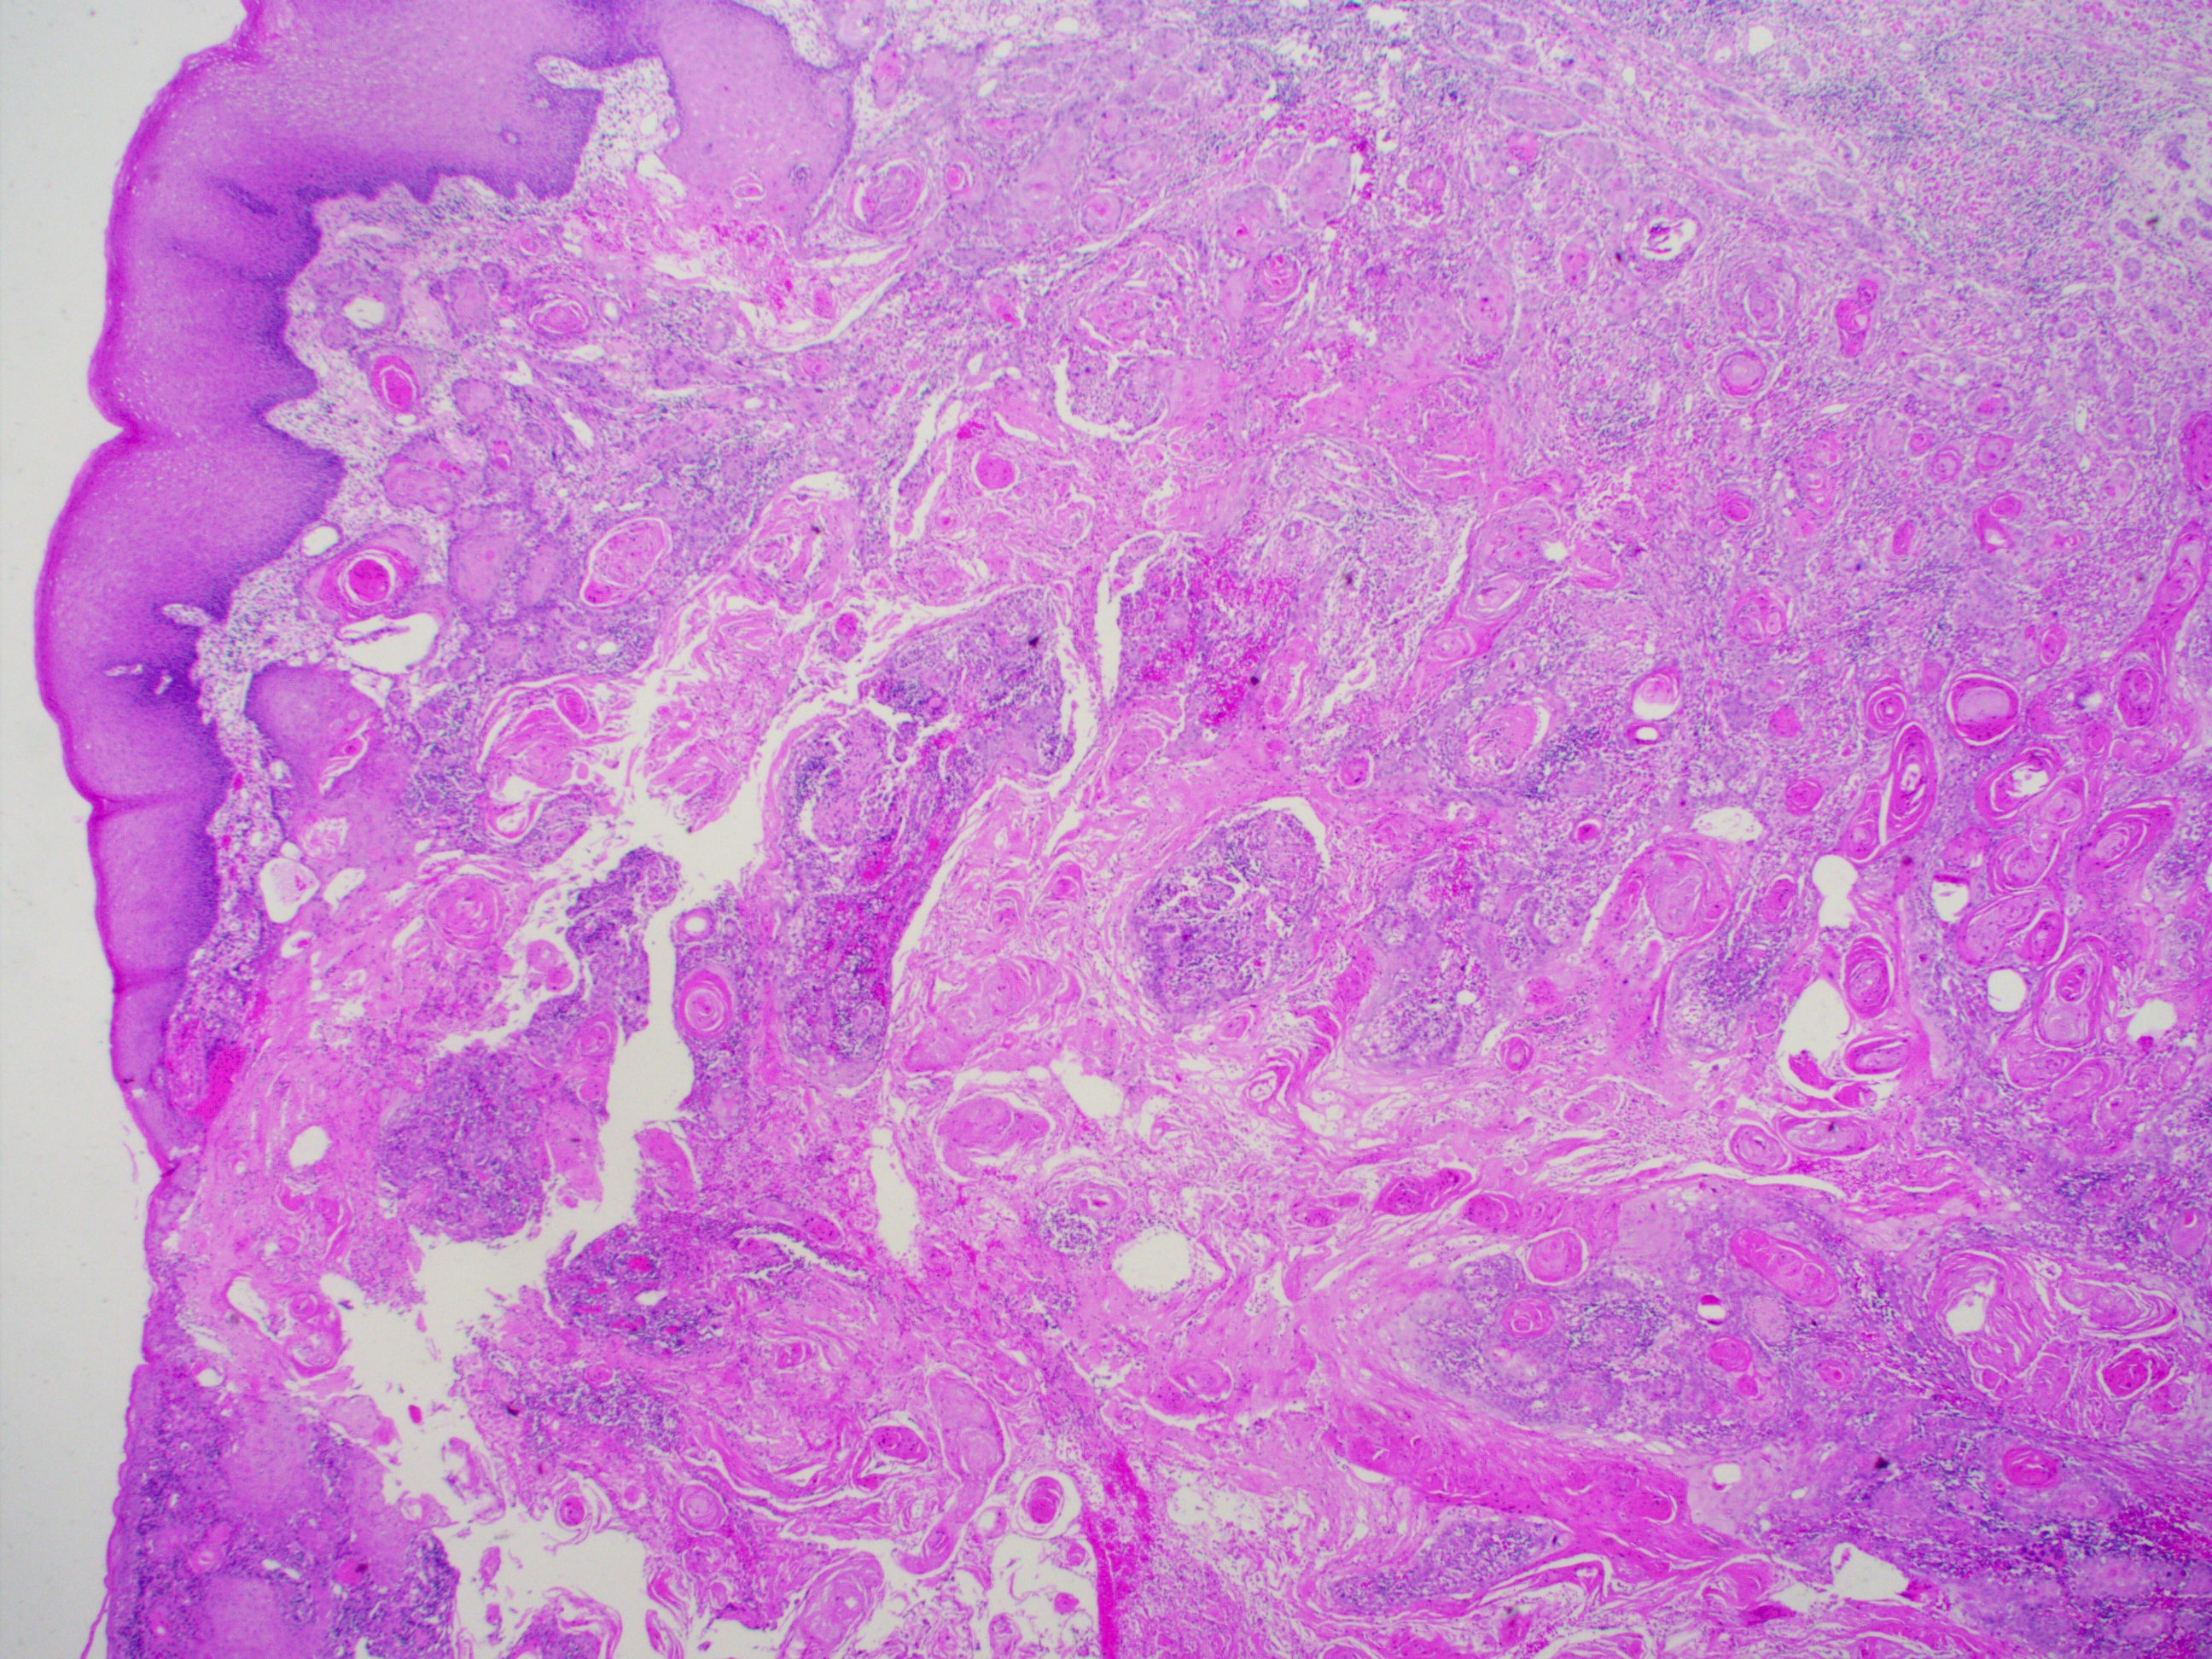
View 1: ×20.
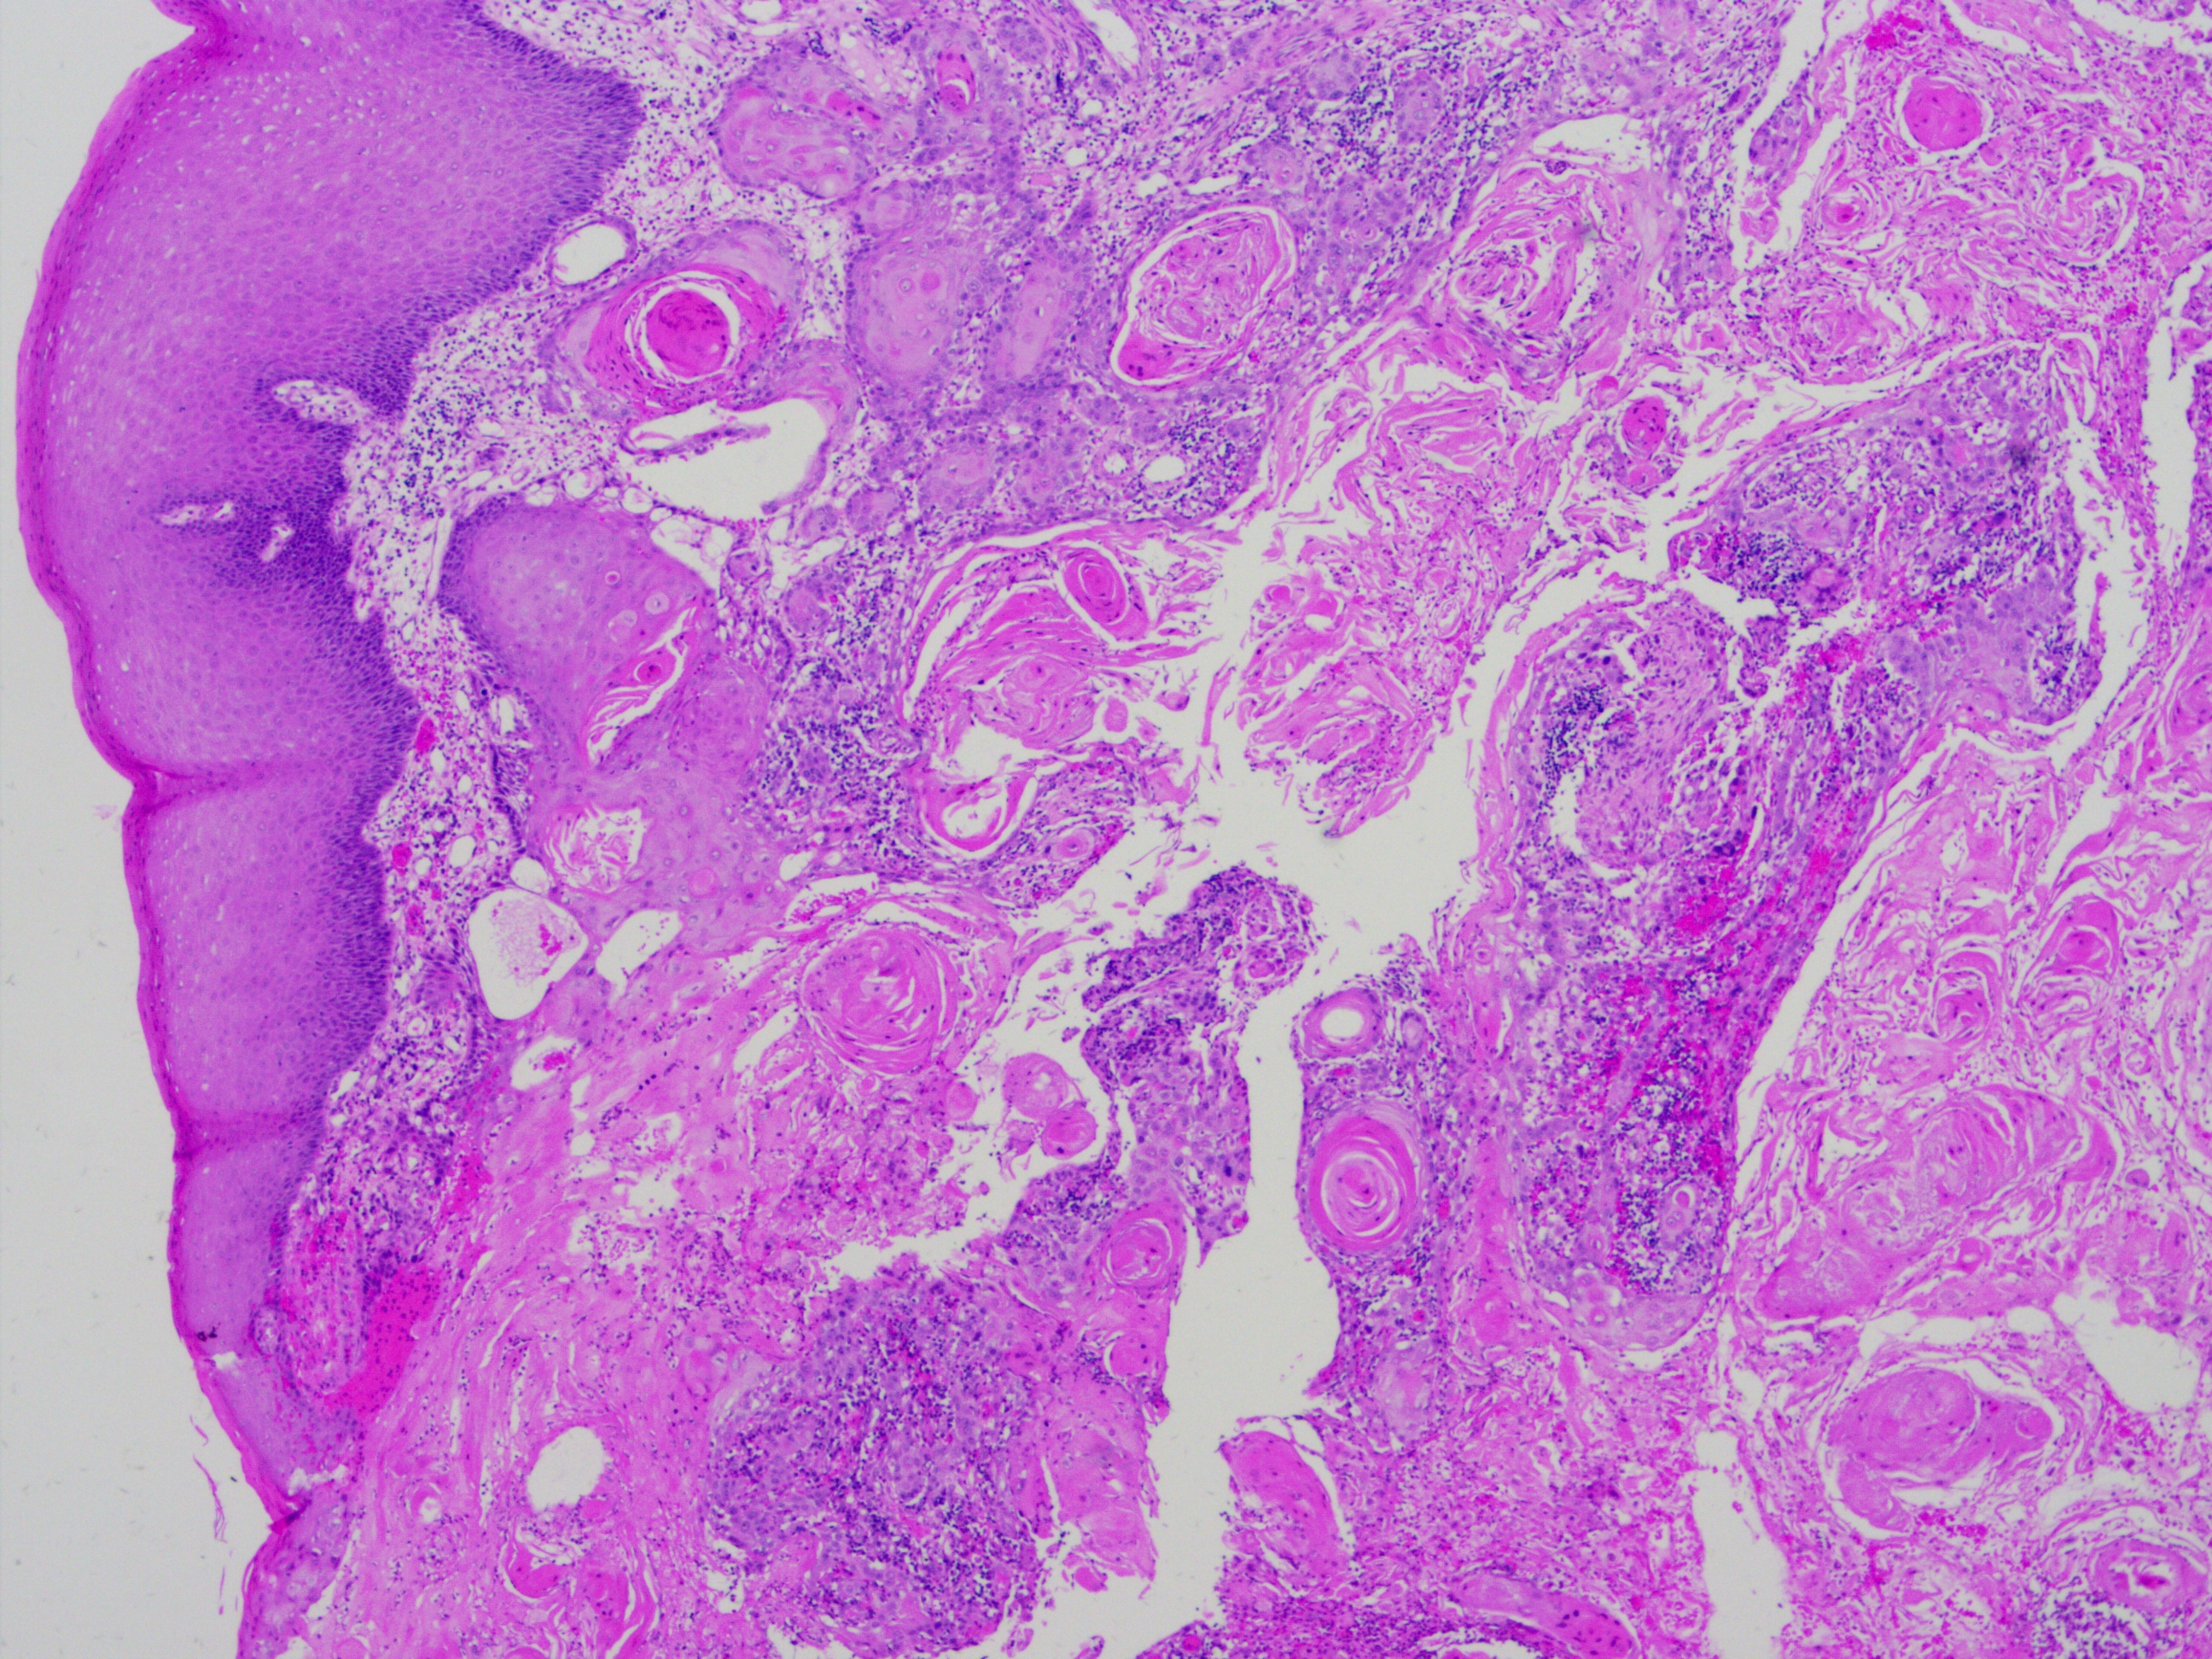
View 2: ×40.
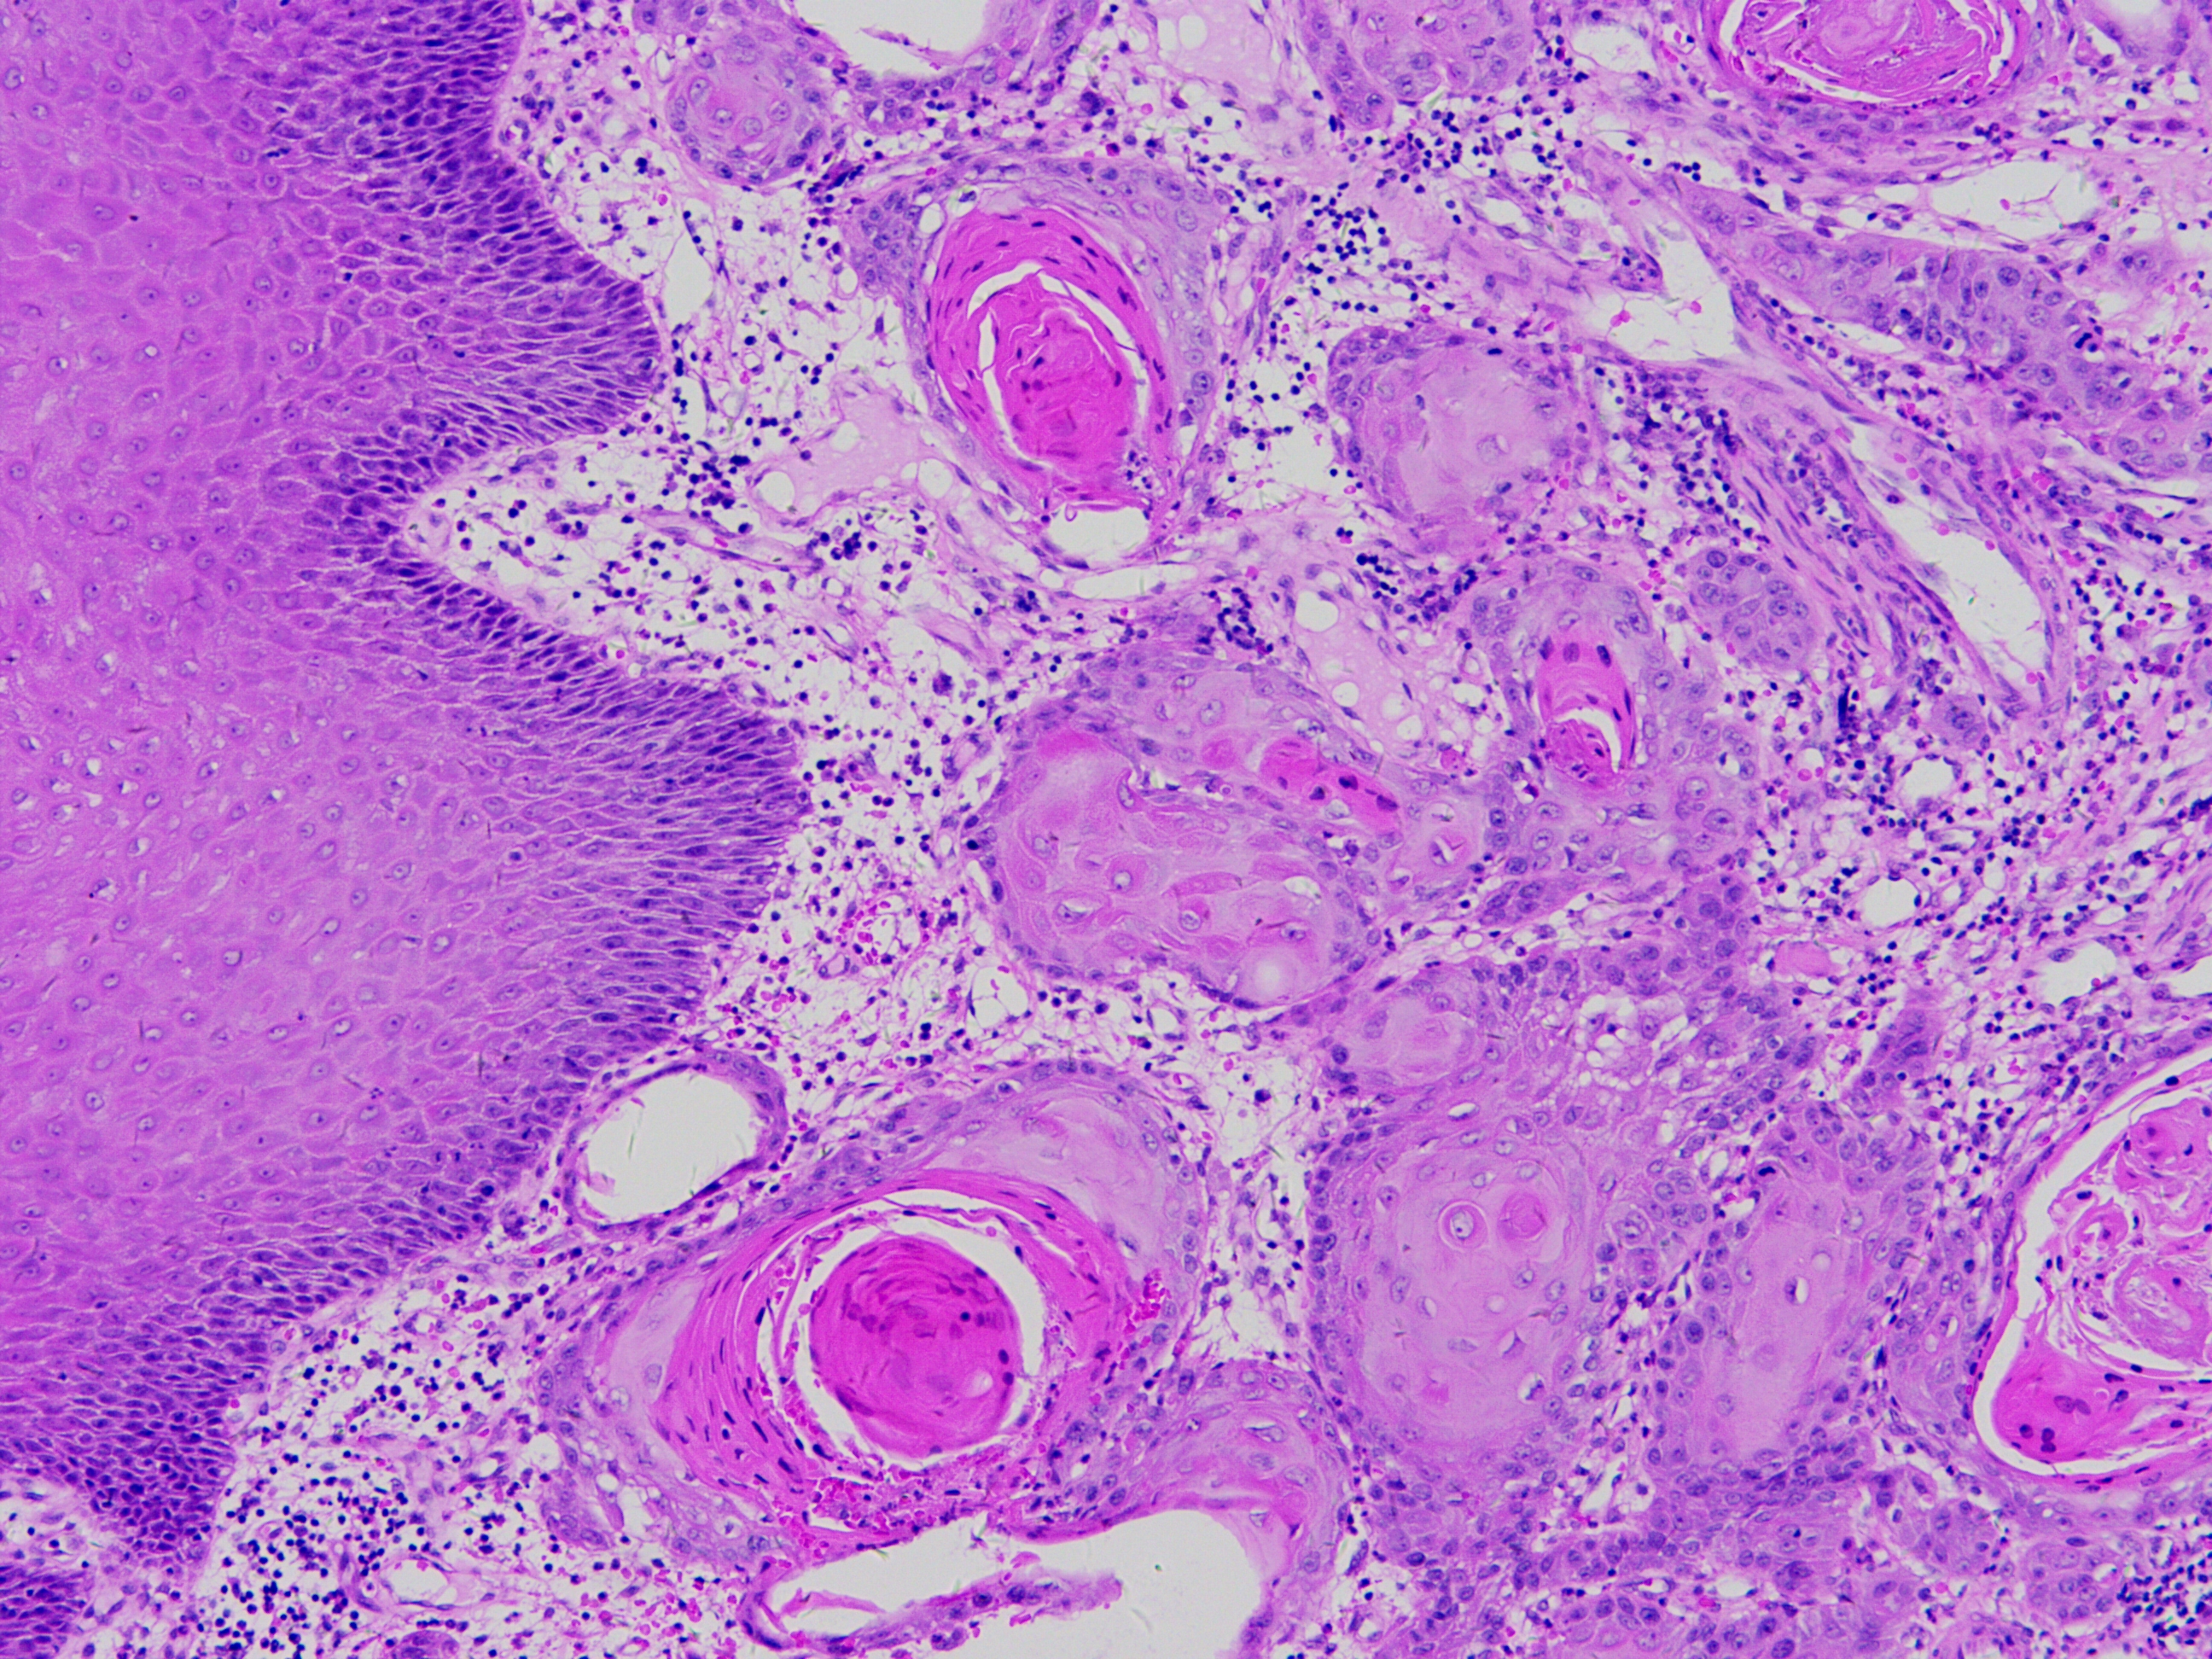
View 3: ×100.
Paraffin section from the tongue, H&E: three views of one area from the lesion.
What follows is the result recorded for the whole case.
The patient's tumor was reported as well differentiated oral squamous cell carcinoma.